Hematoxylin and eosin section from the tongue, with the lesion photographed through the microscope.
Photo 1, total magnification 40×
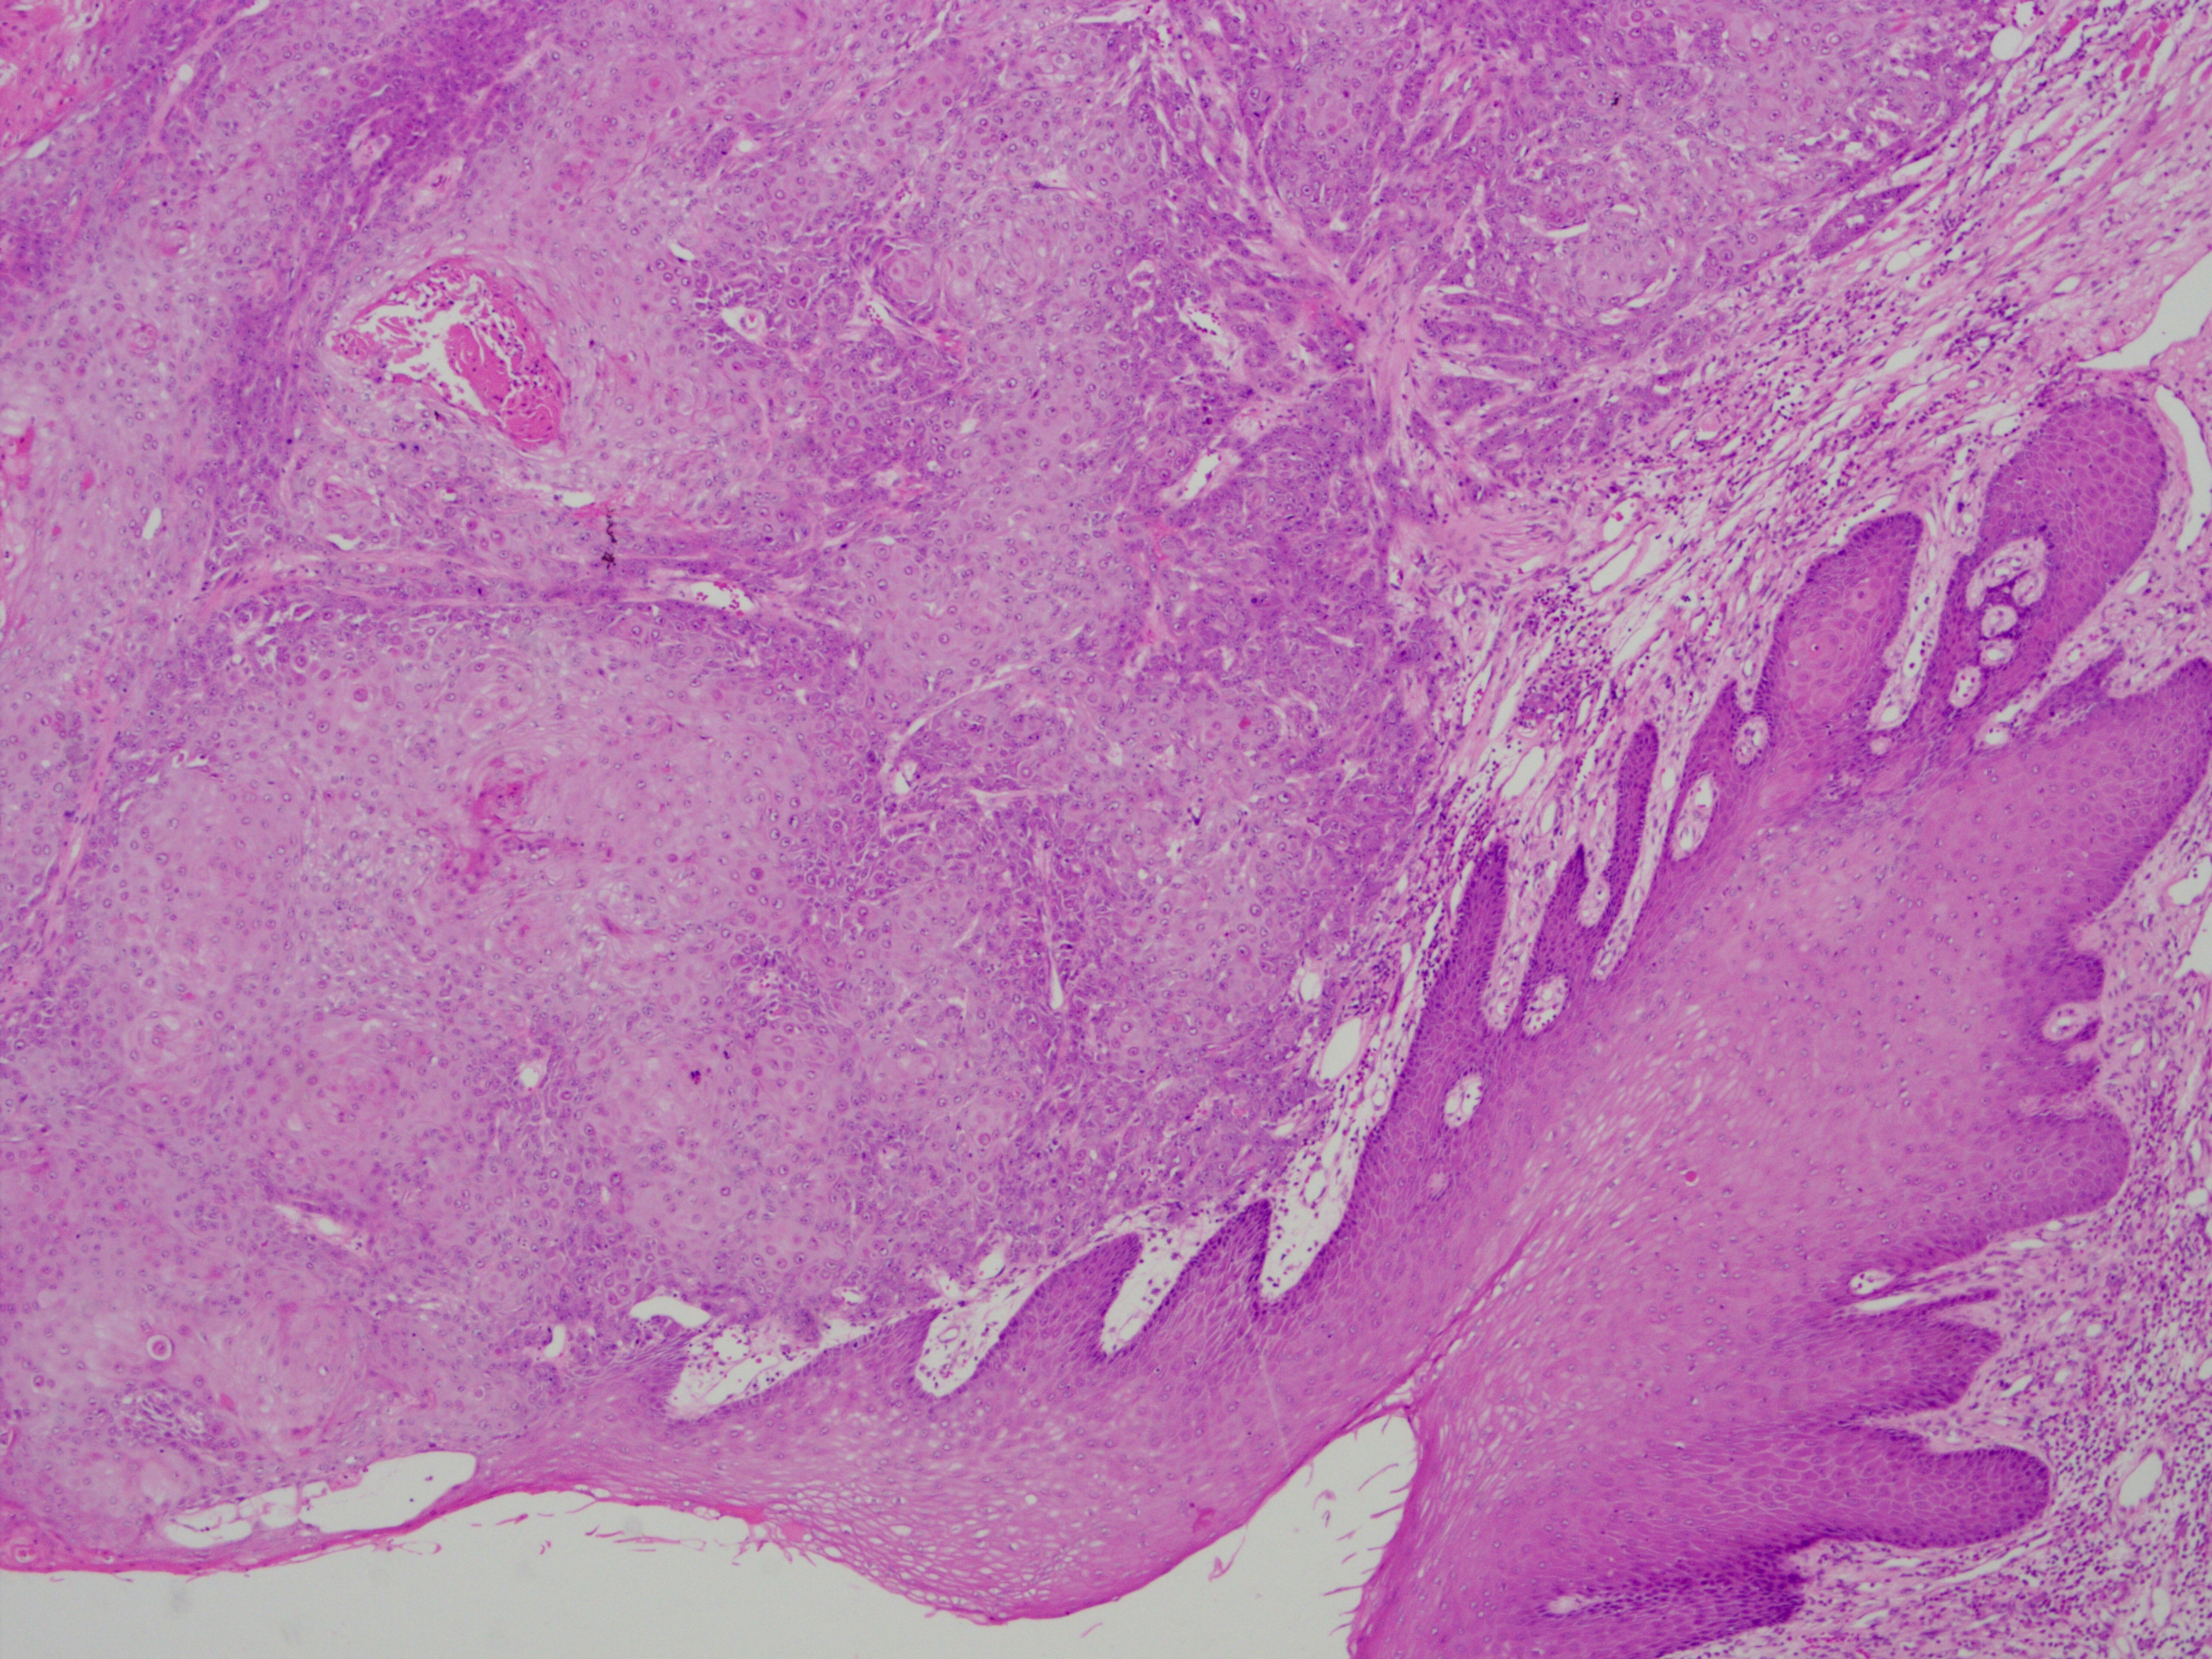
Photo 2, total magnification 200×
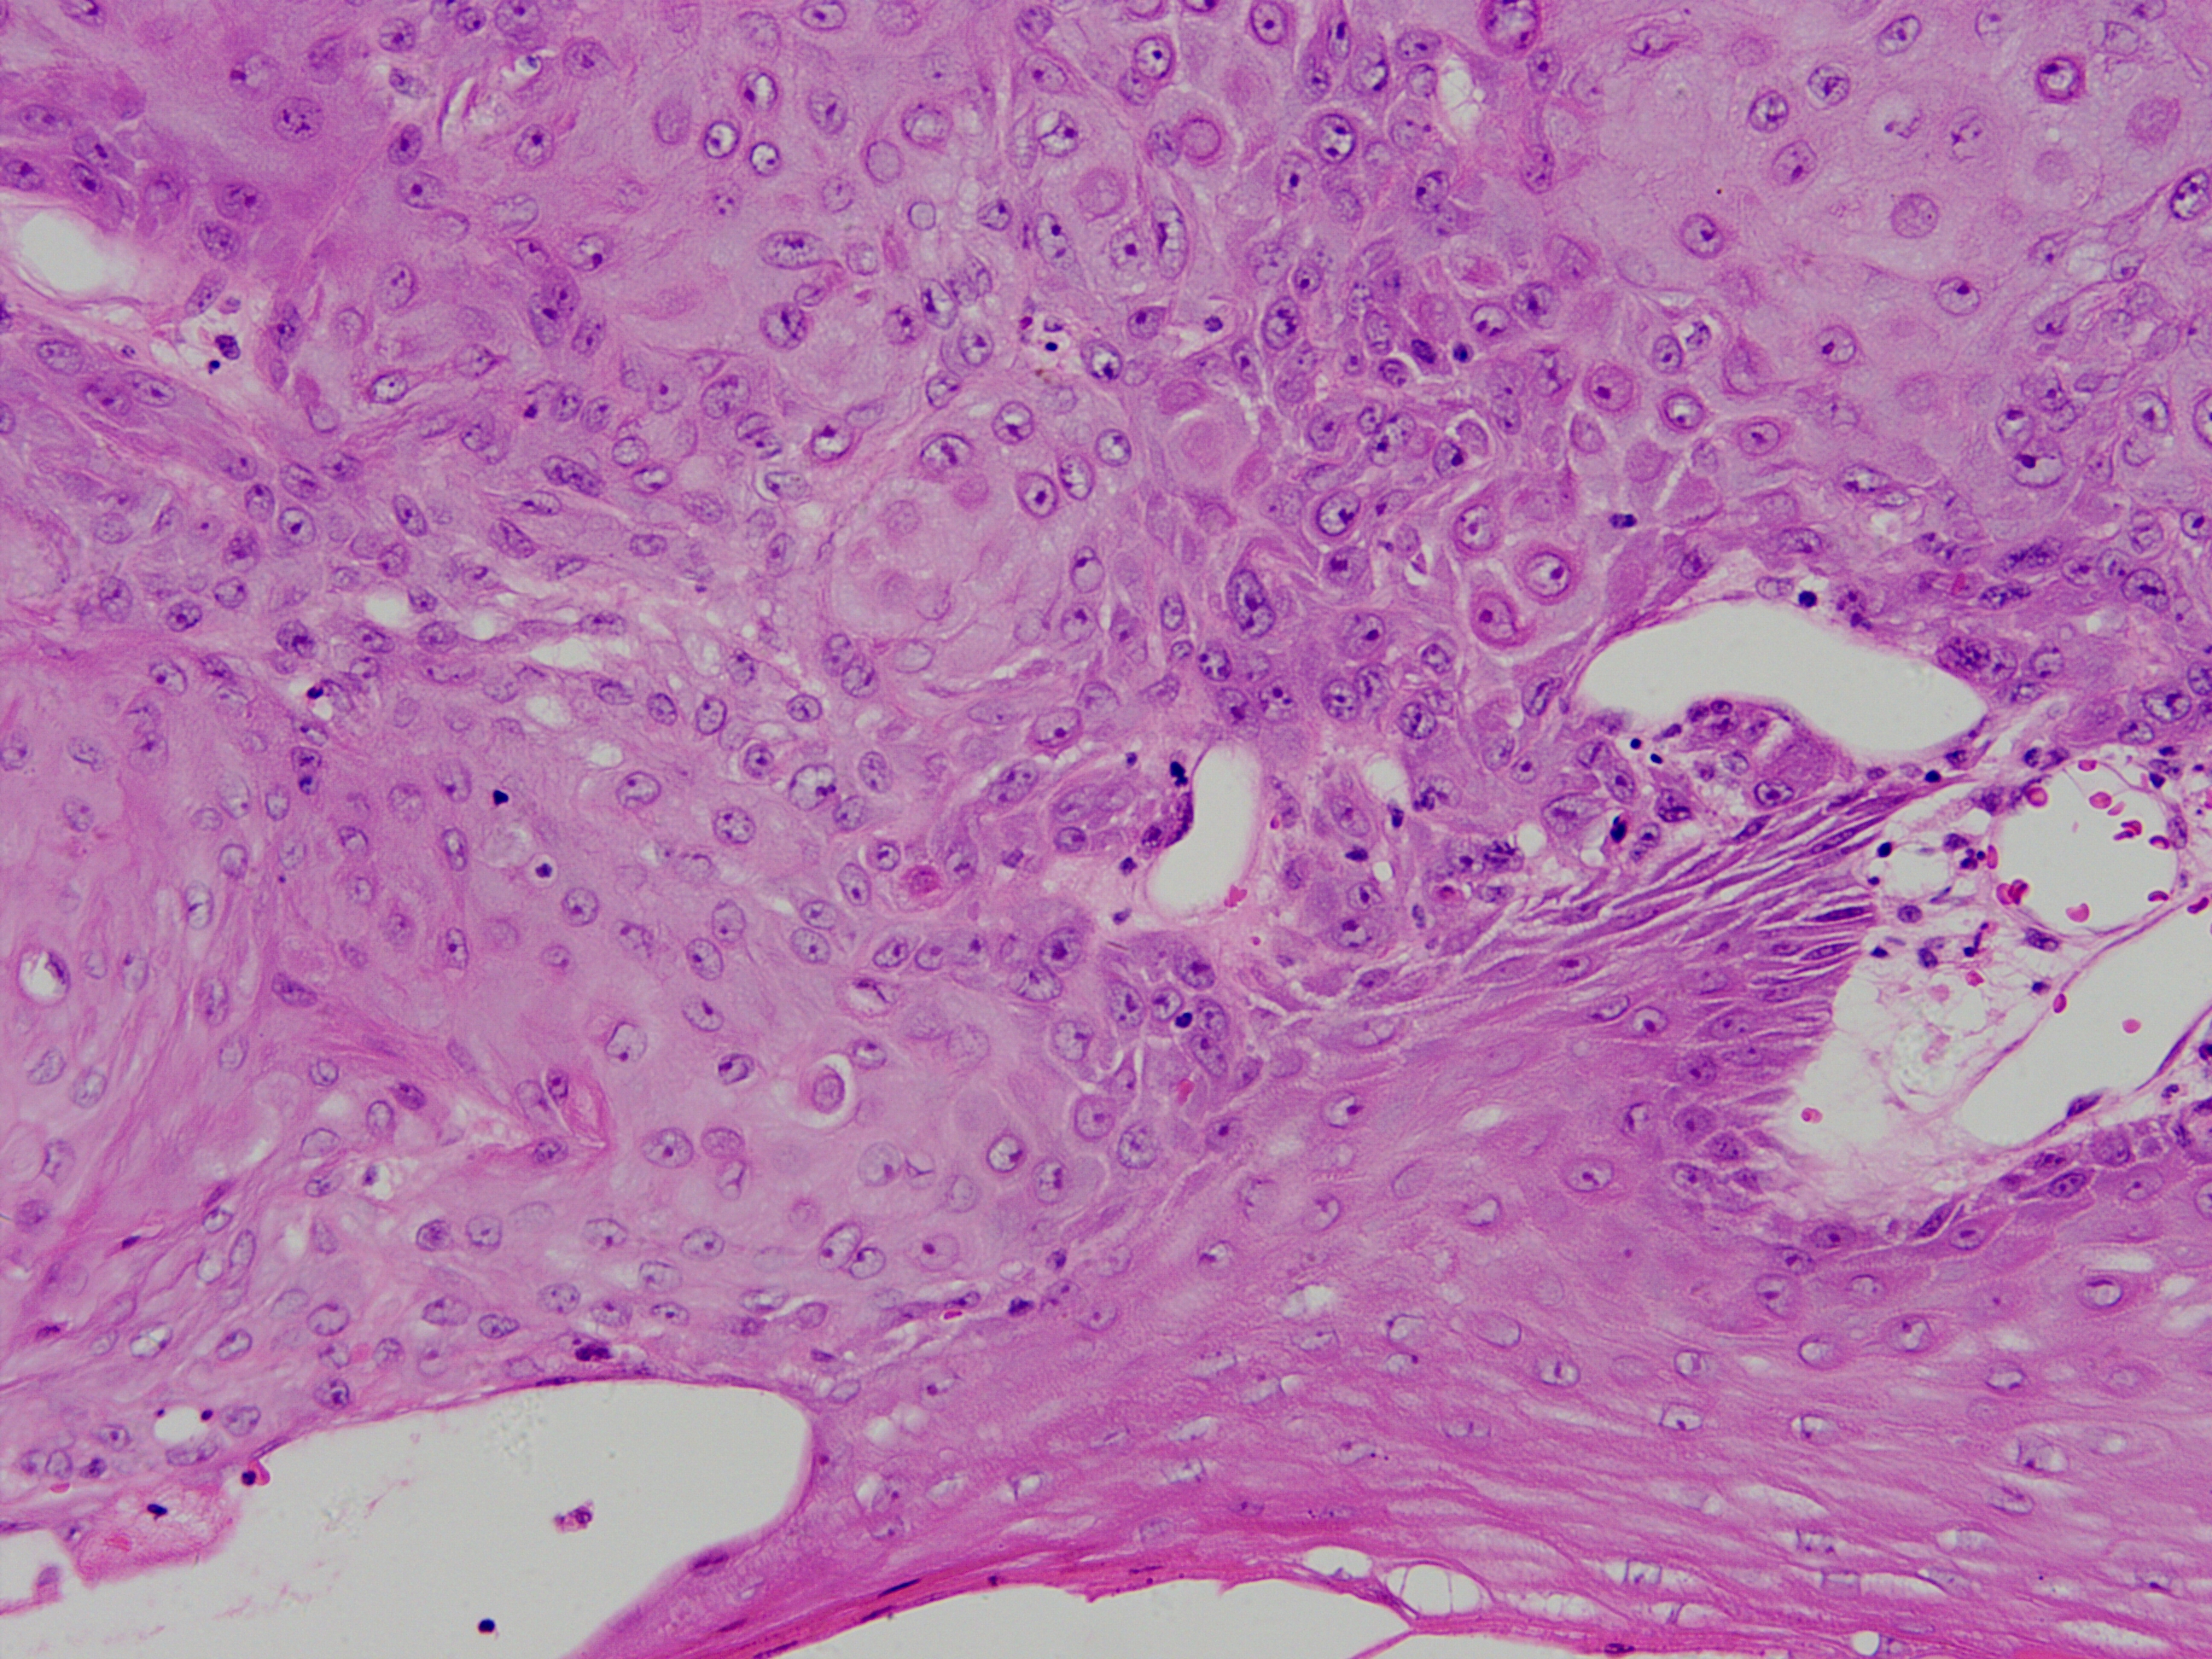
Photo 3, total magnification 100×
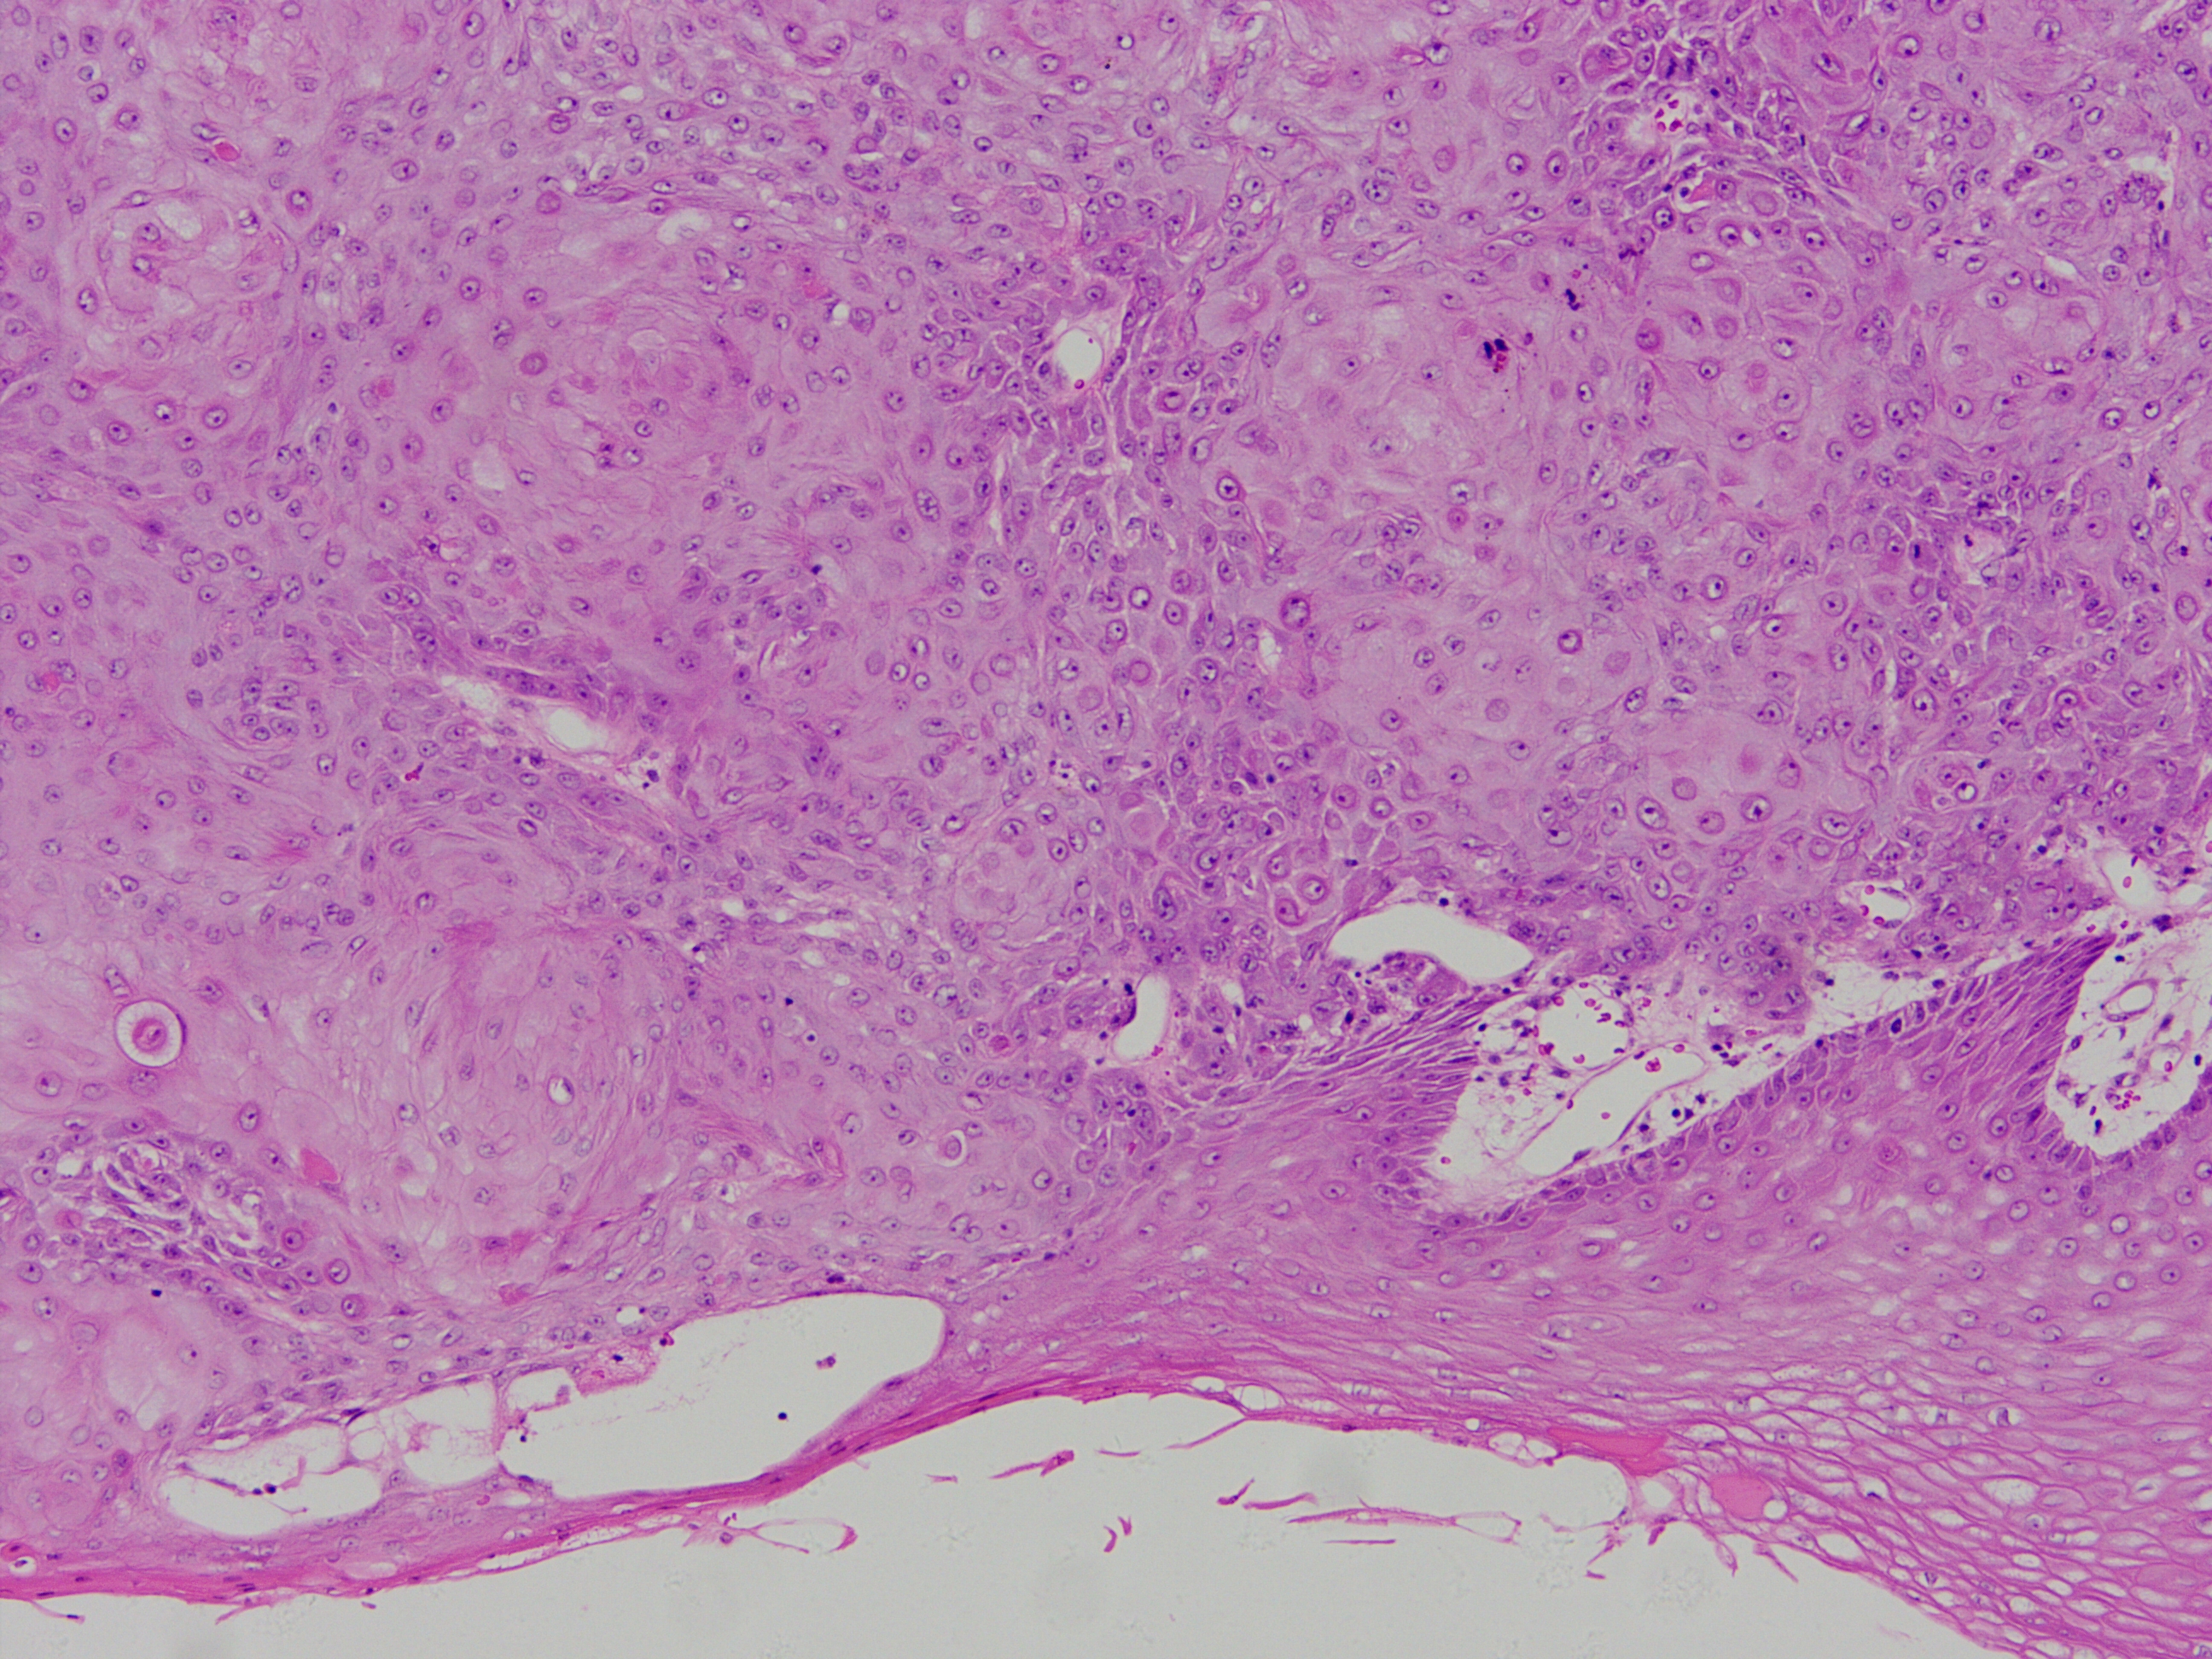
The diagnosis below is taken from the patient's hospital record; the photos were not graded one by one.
Diagnosis: squamous cell carcinoma
Differentiation: moderately differentiated